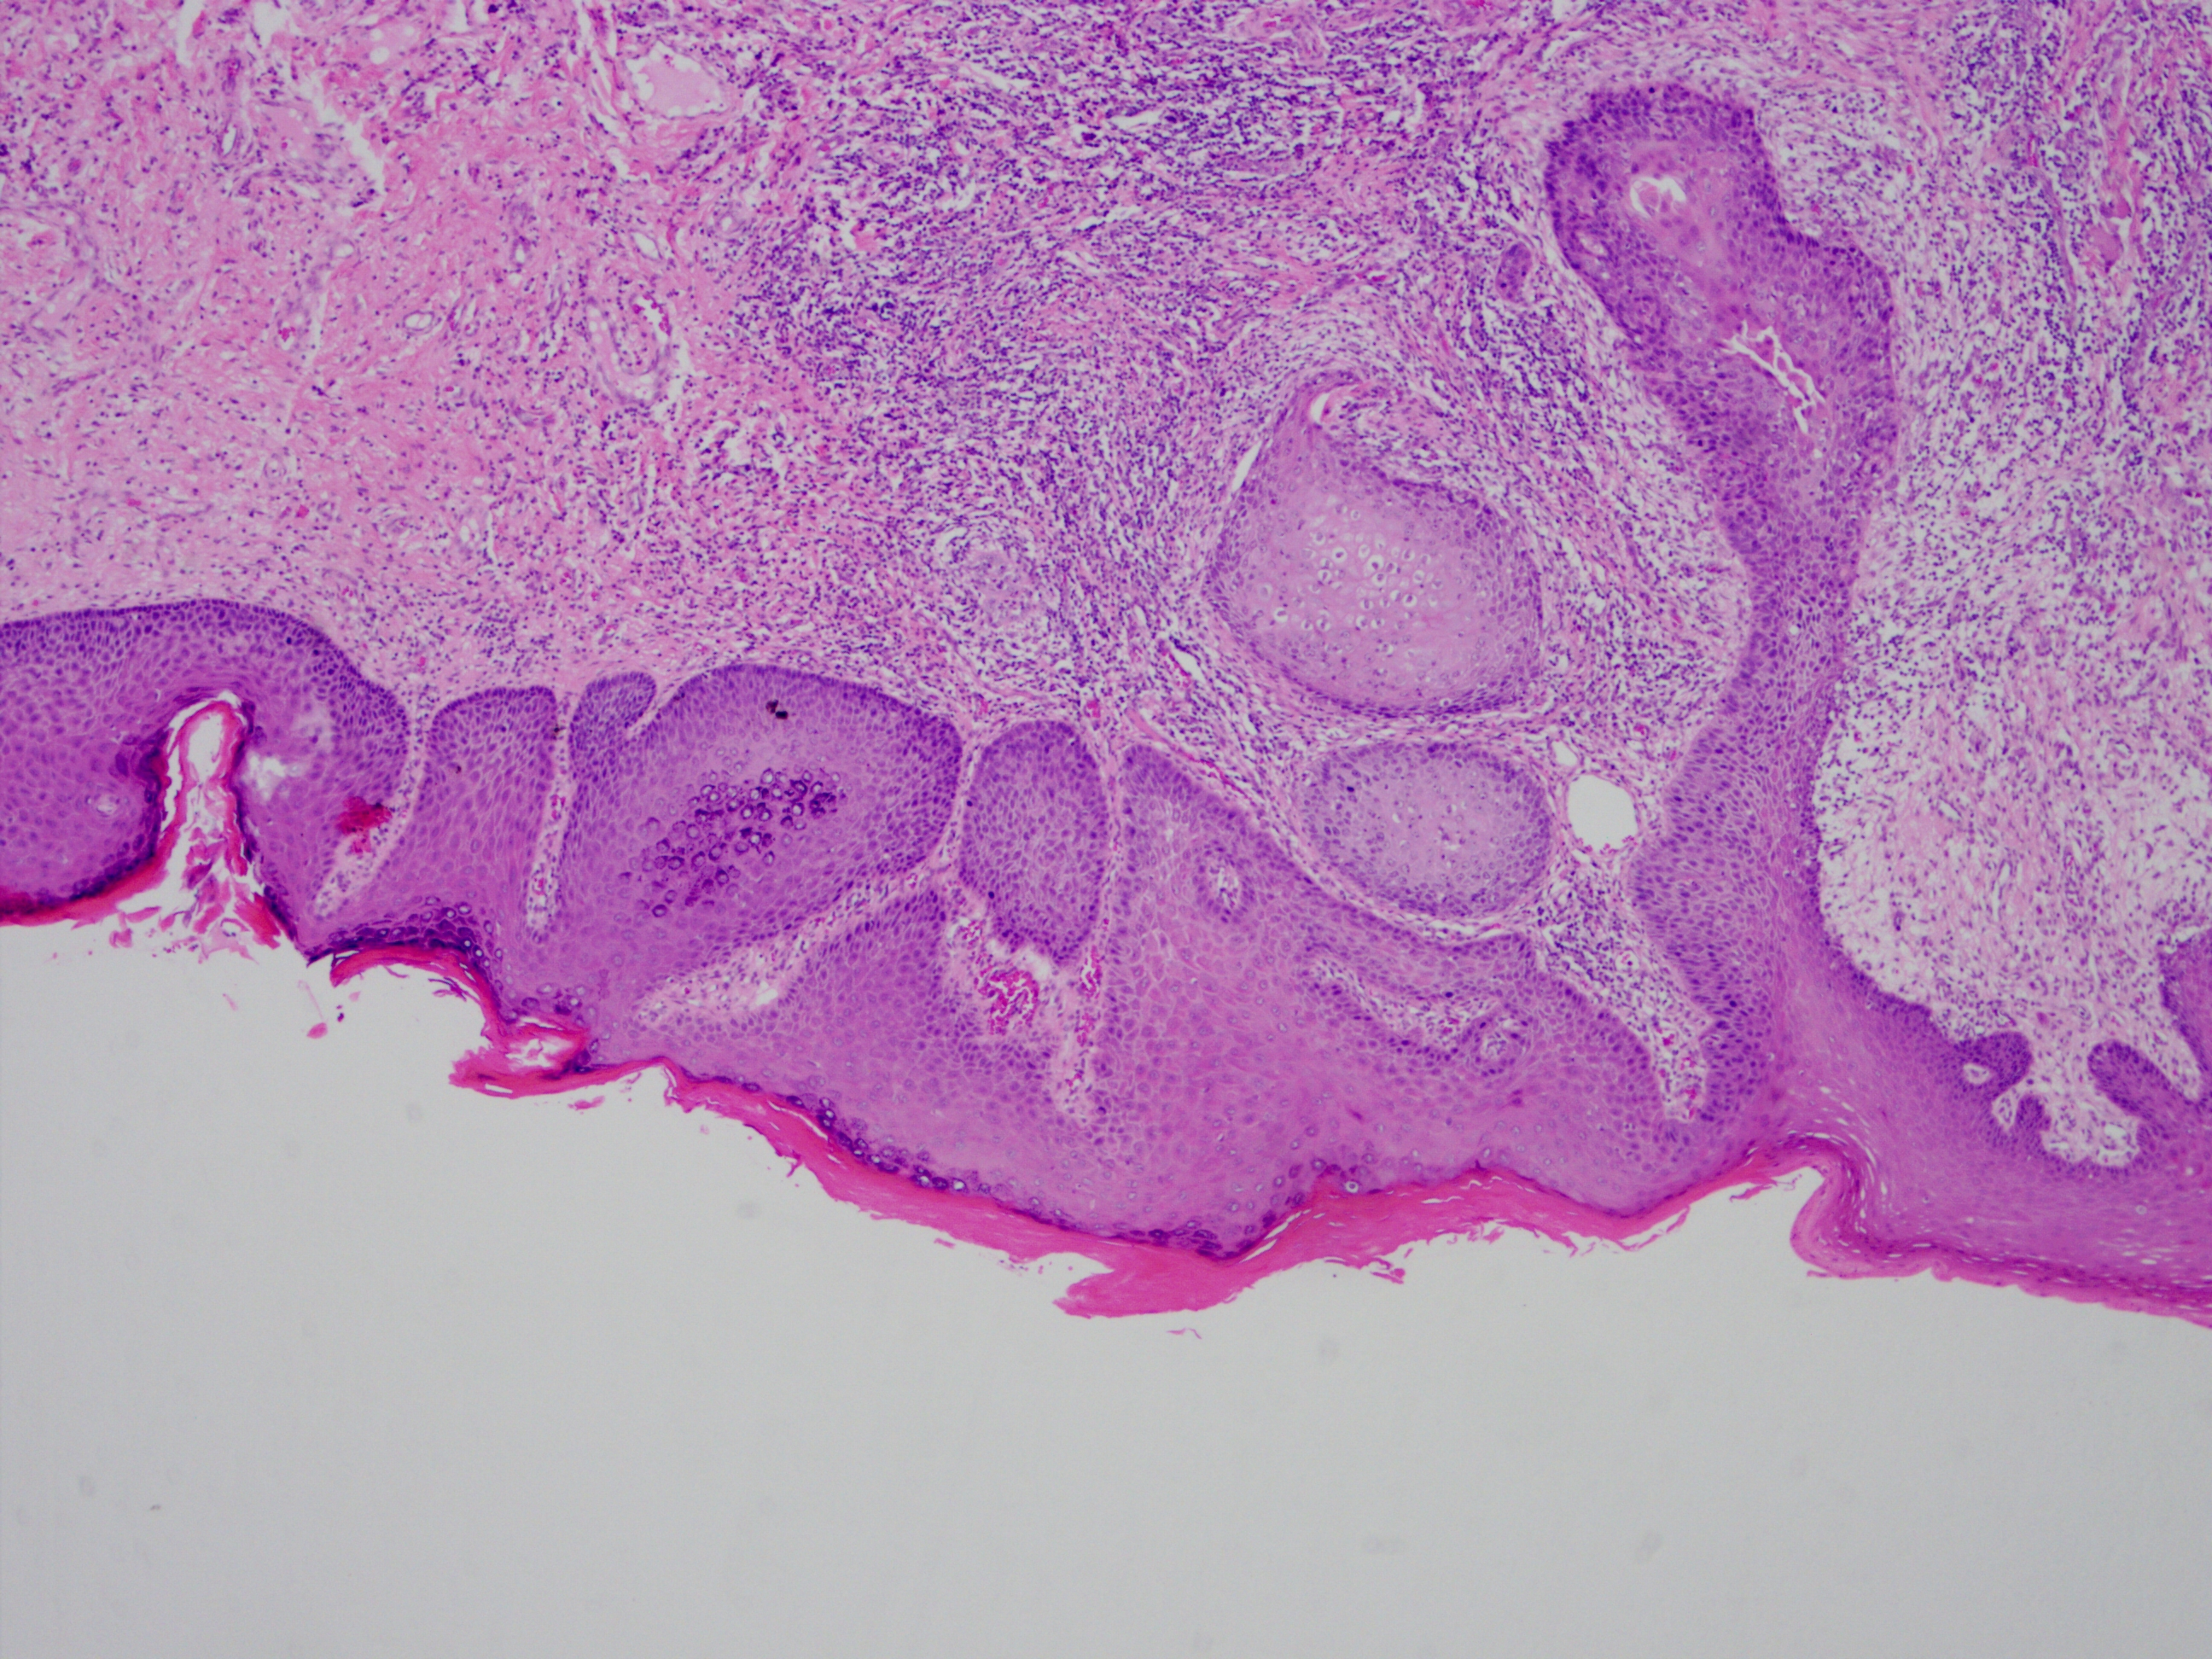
View 1: ×40.
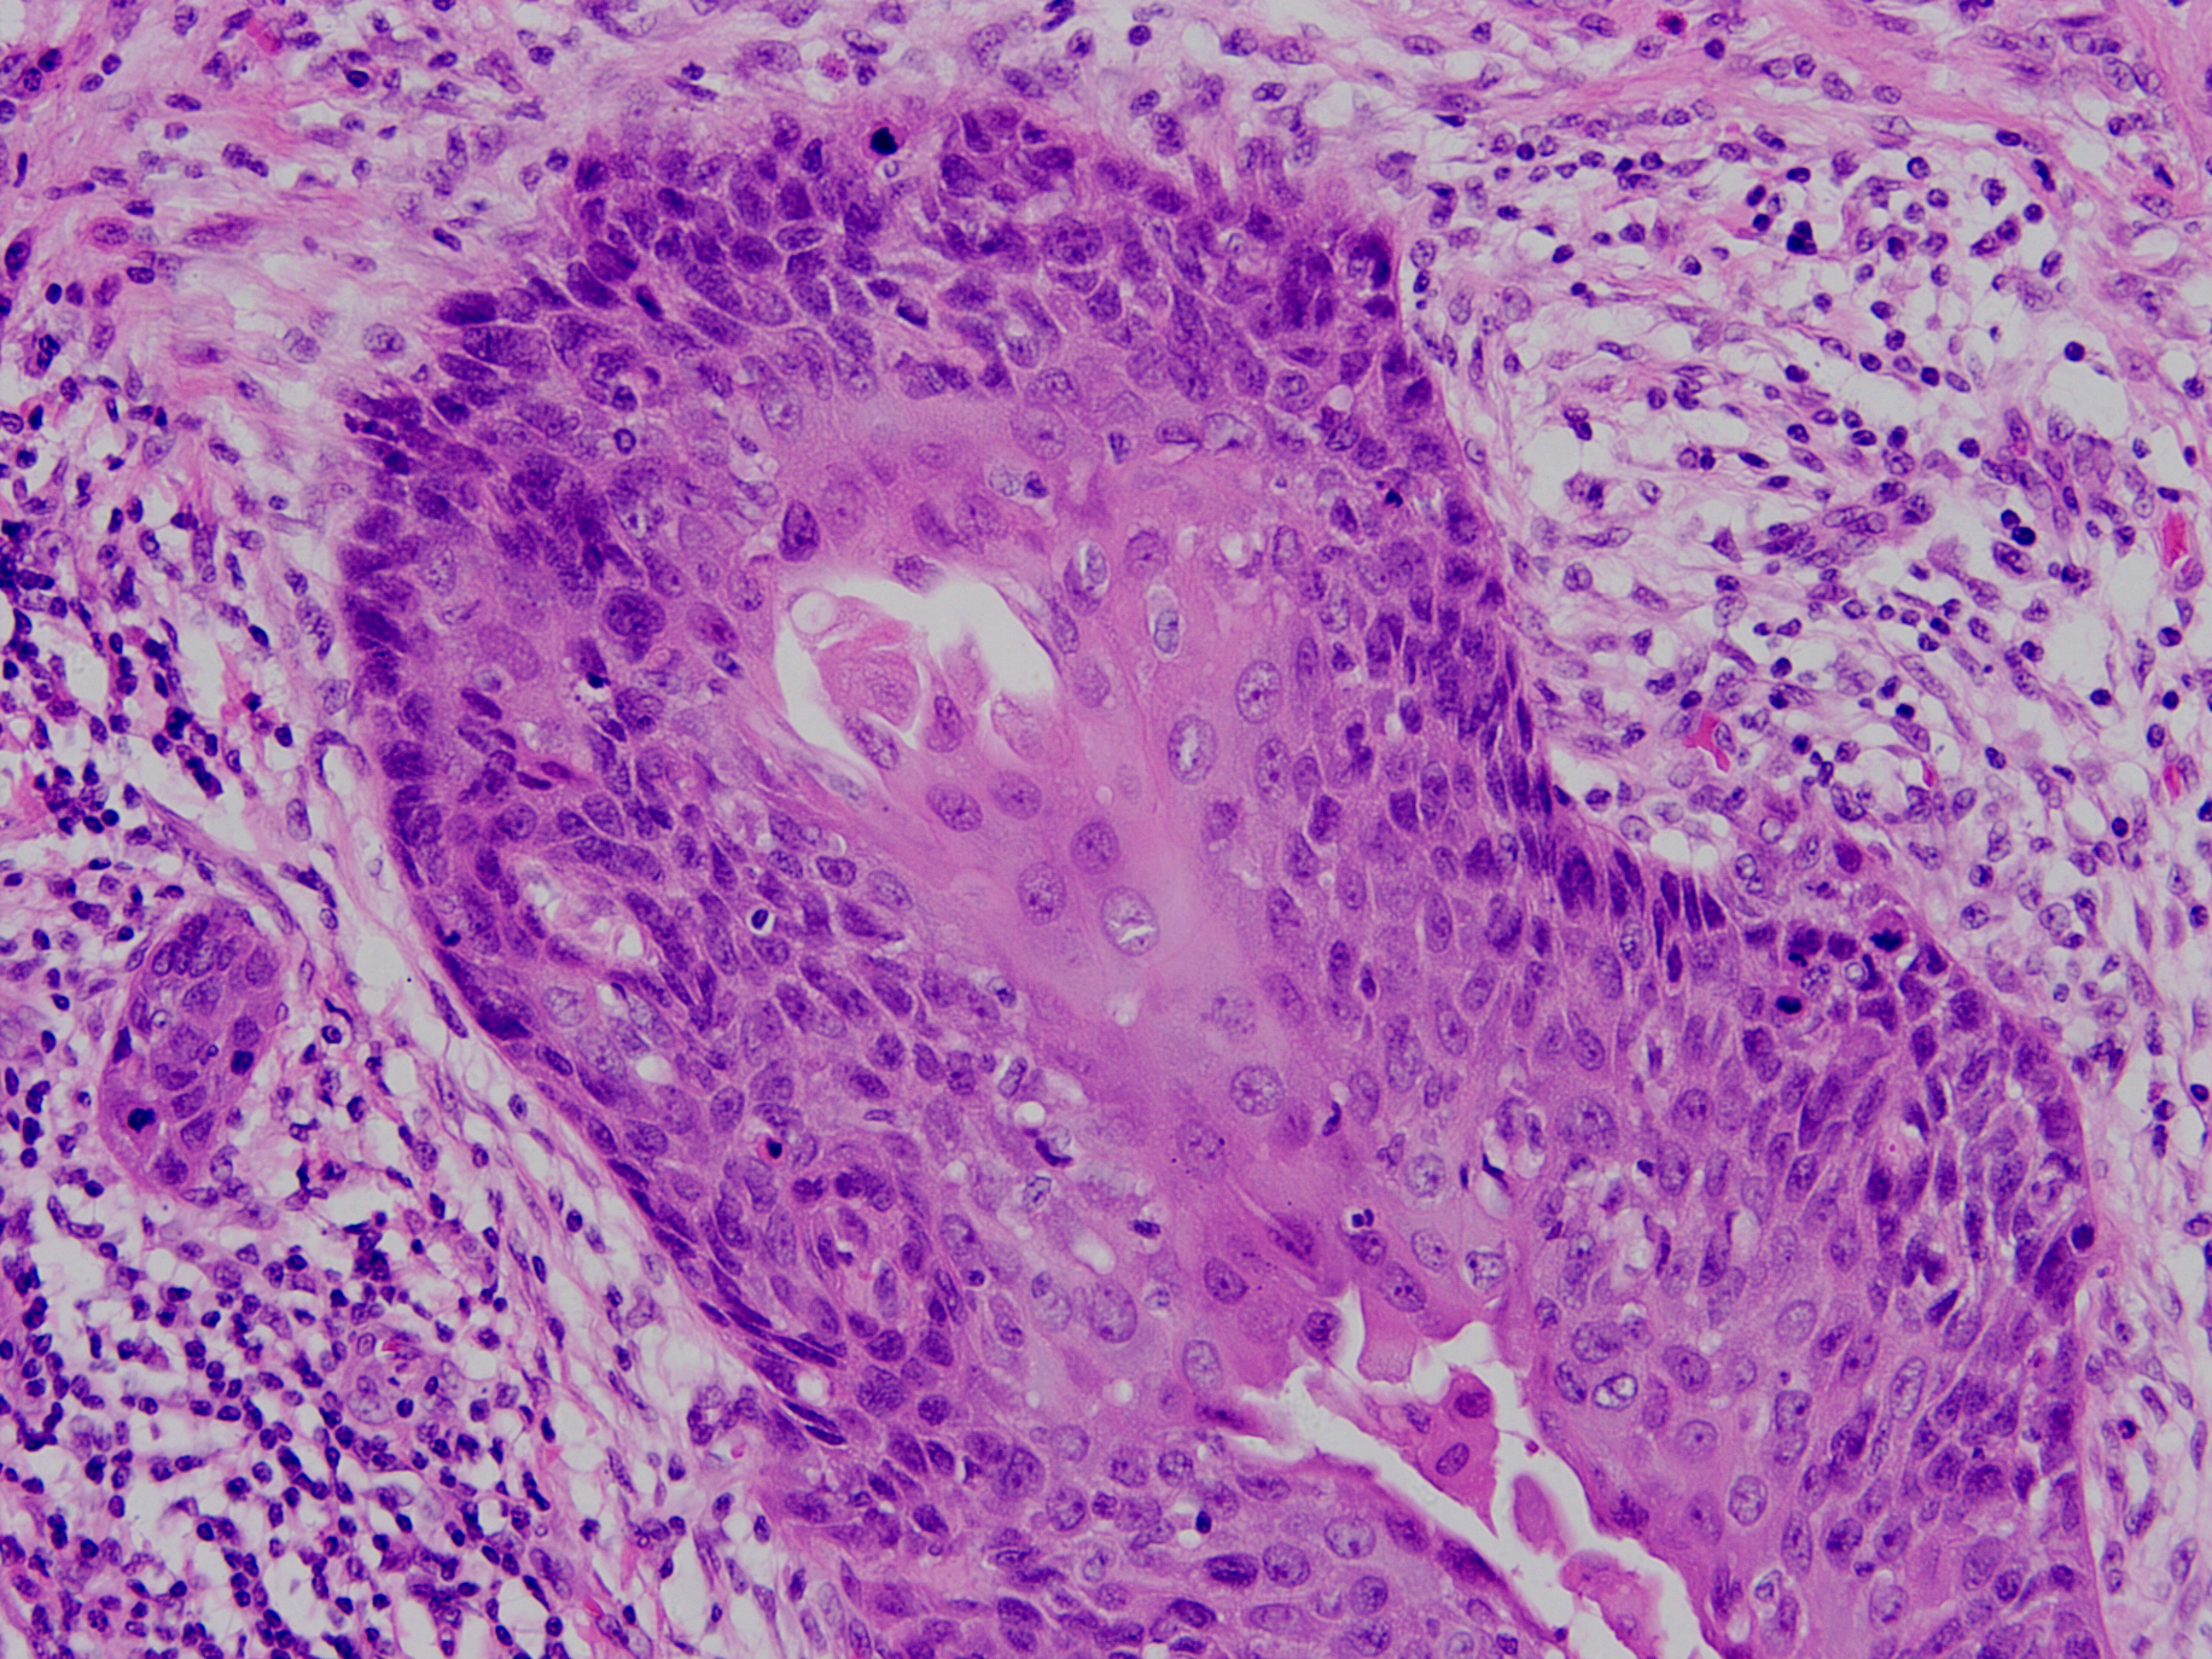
View 2: ×200.
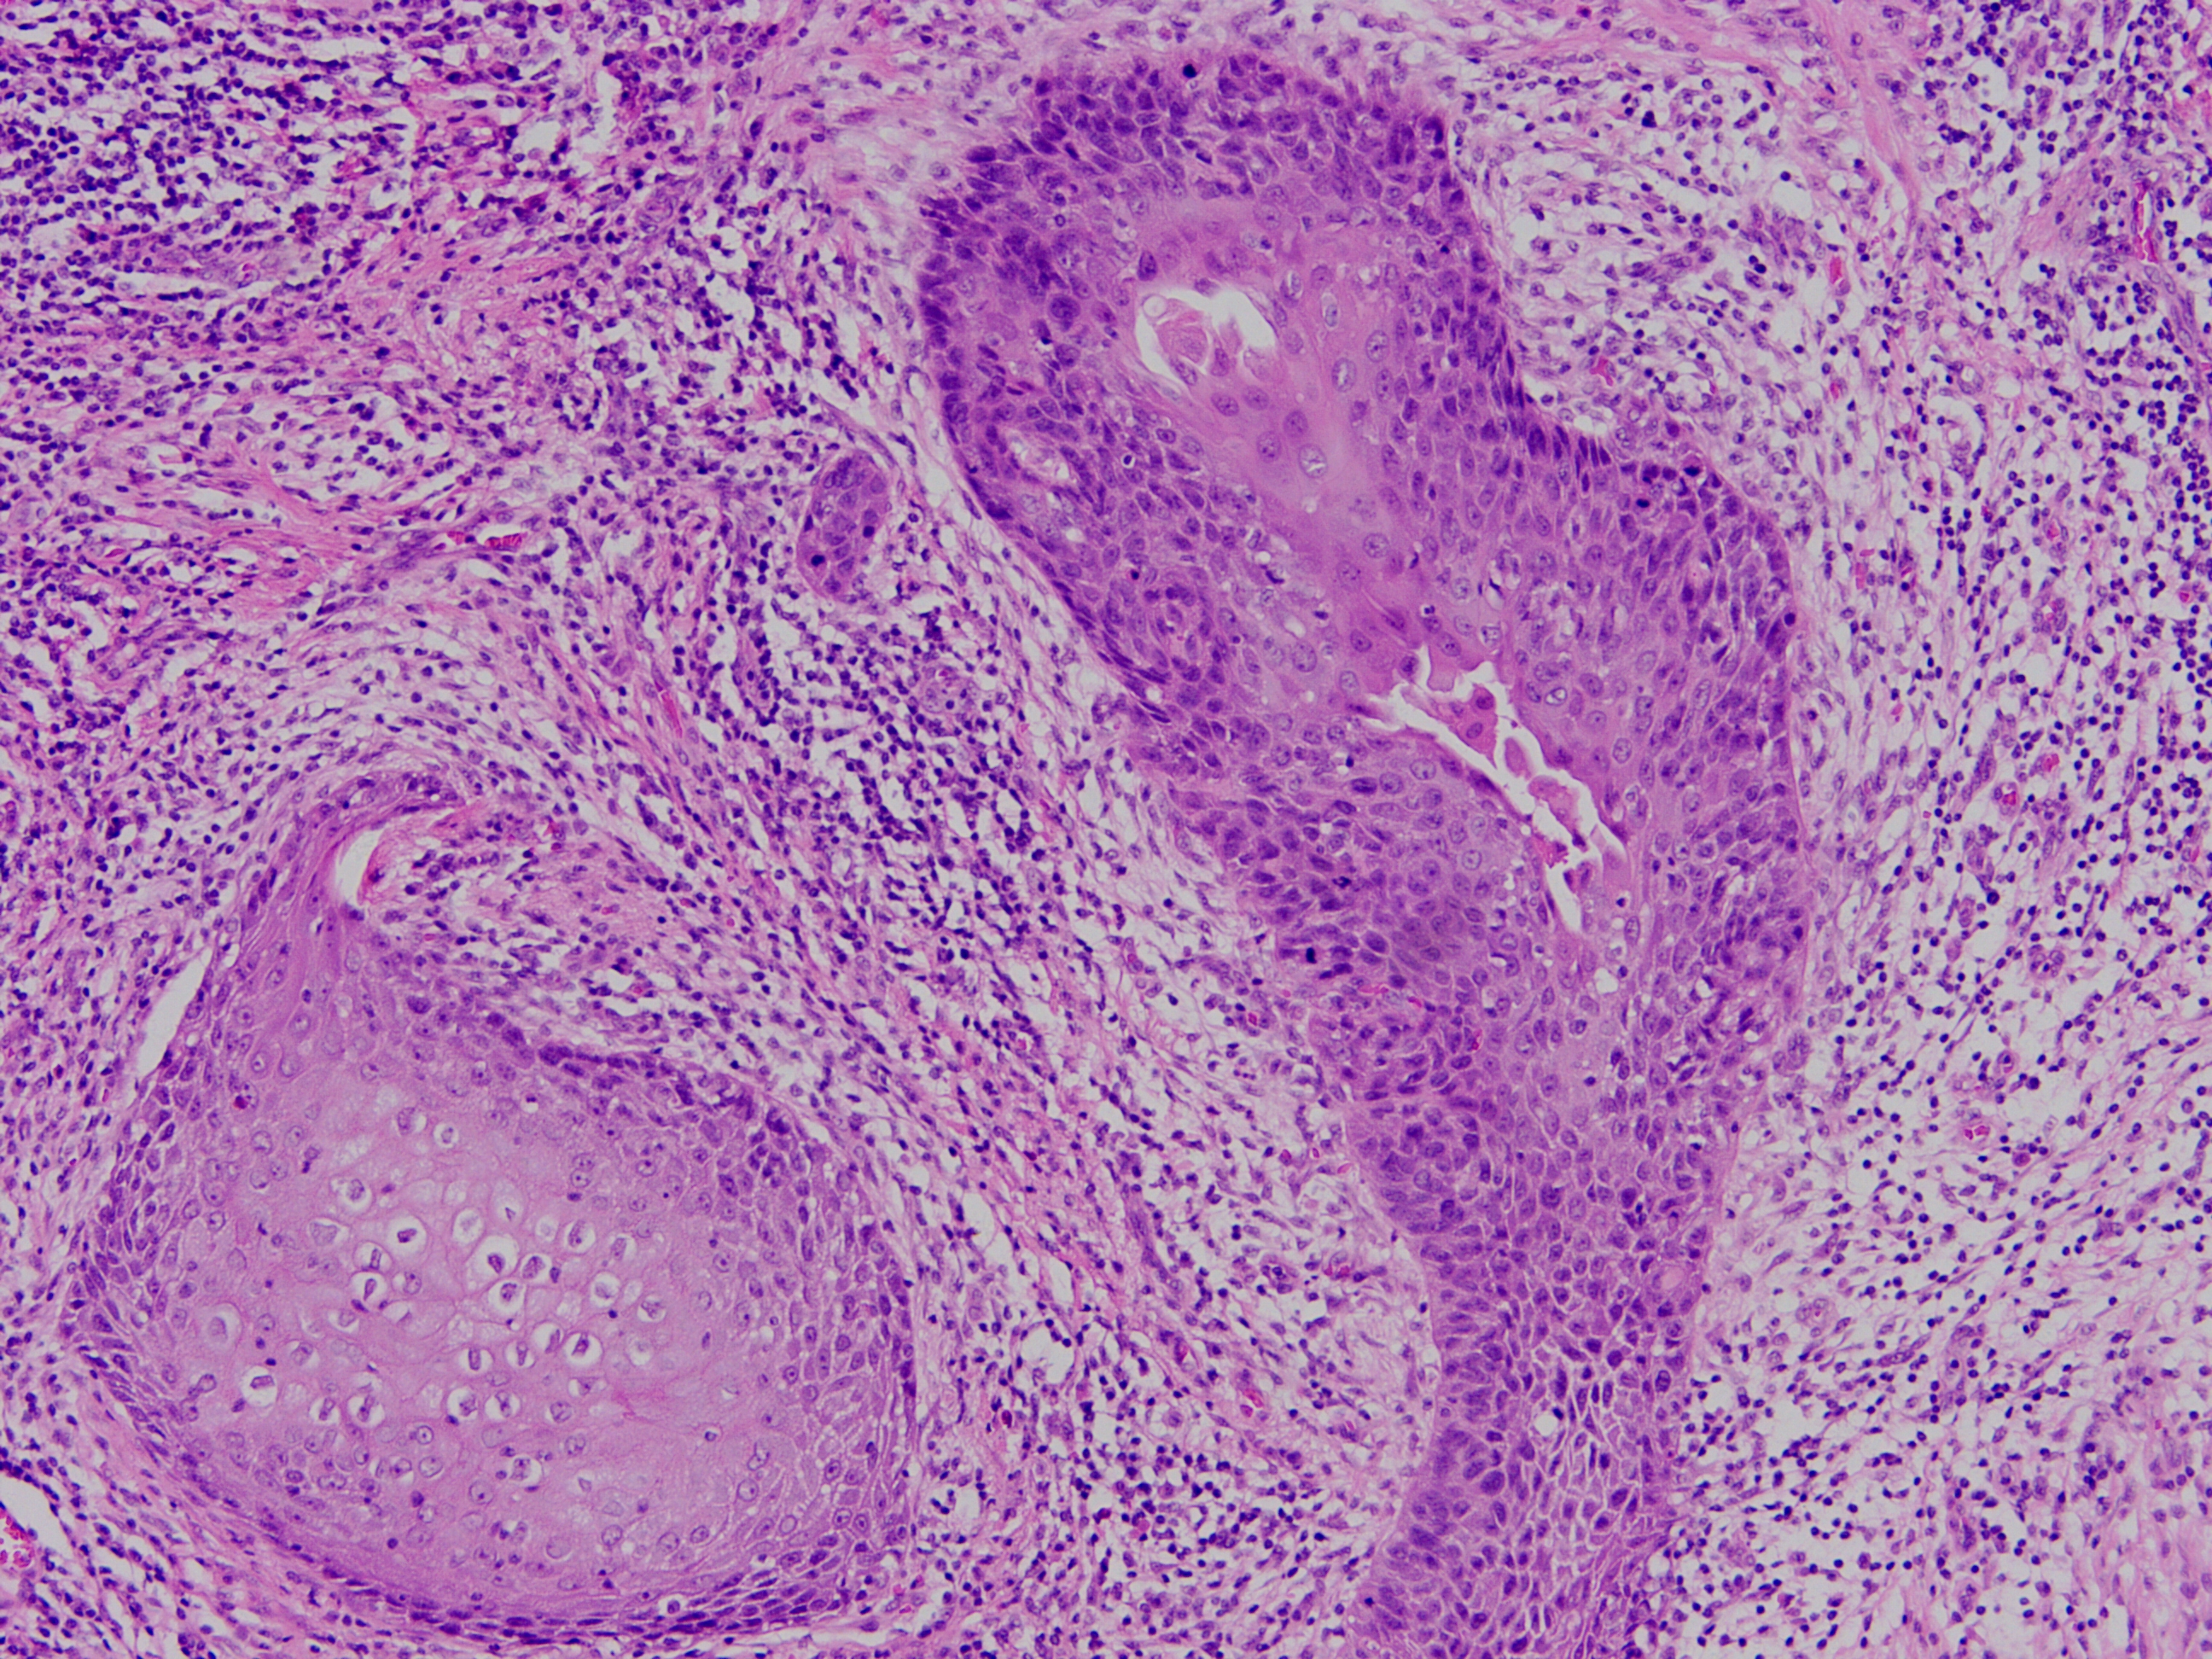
View 3: ×100.
H&E section from the tongue showing the tumor.
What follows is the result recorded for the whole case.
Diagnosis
Moderately differentiated squamous cell carcinoma of the tongue.